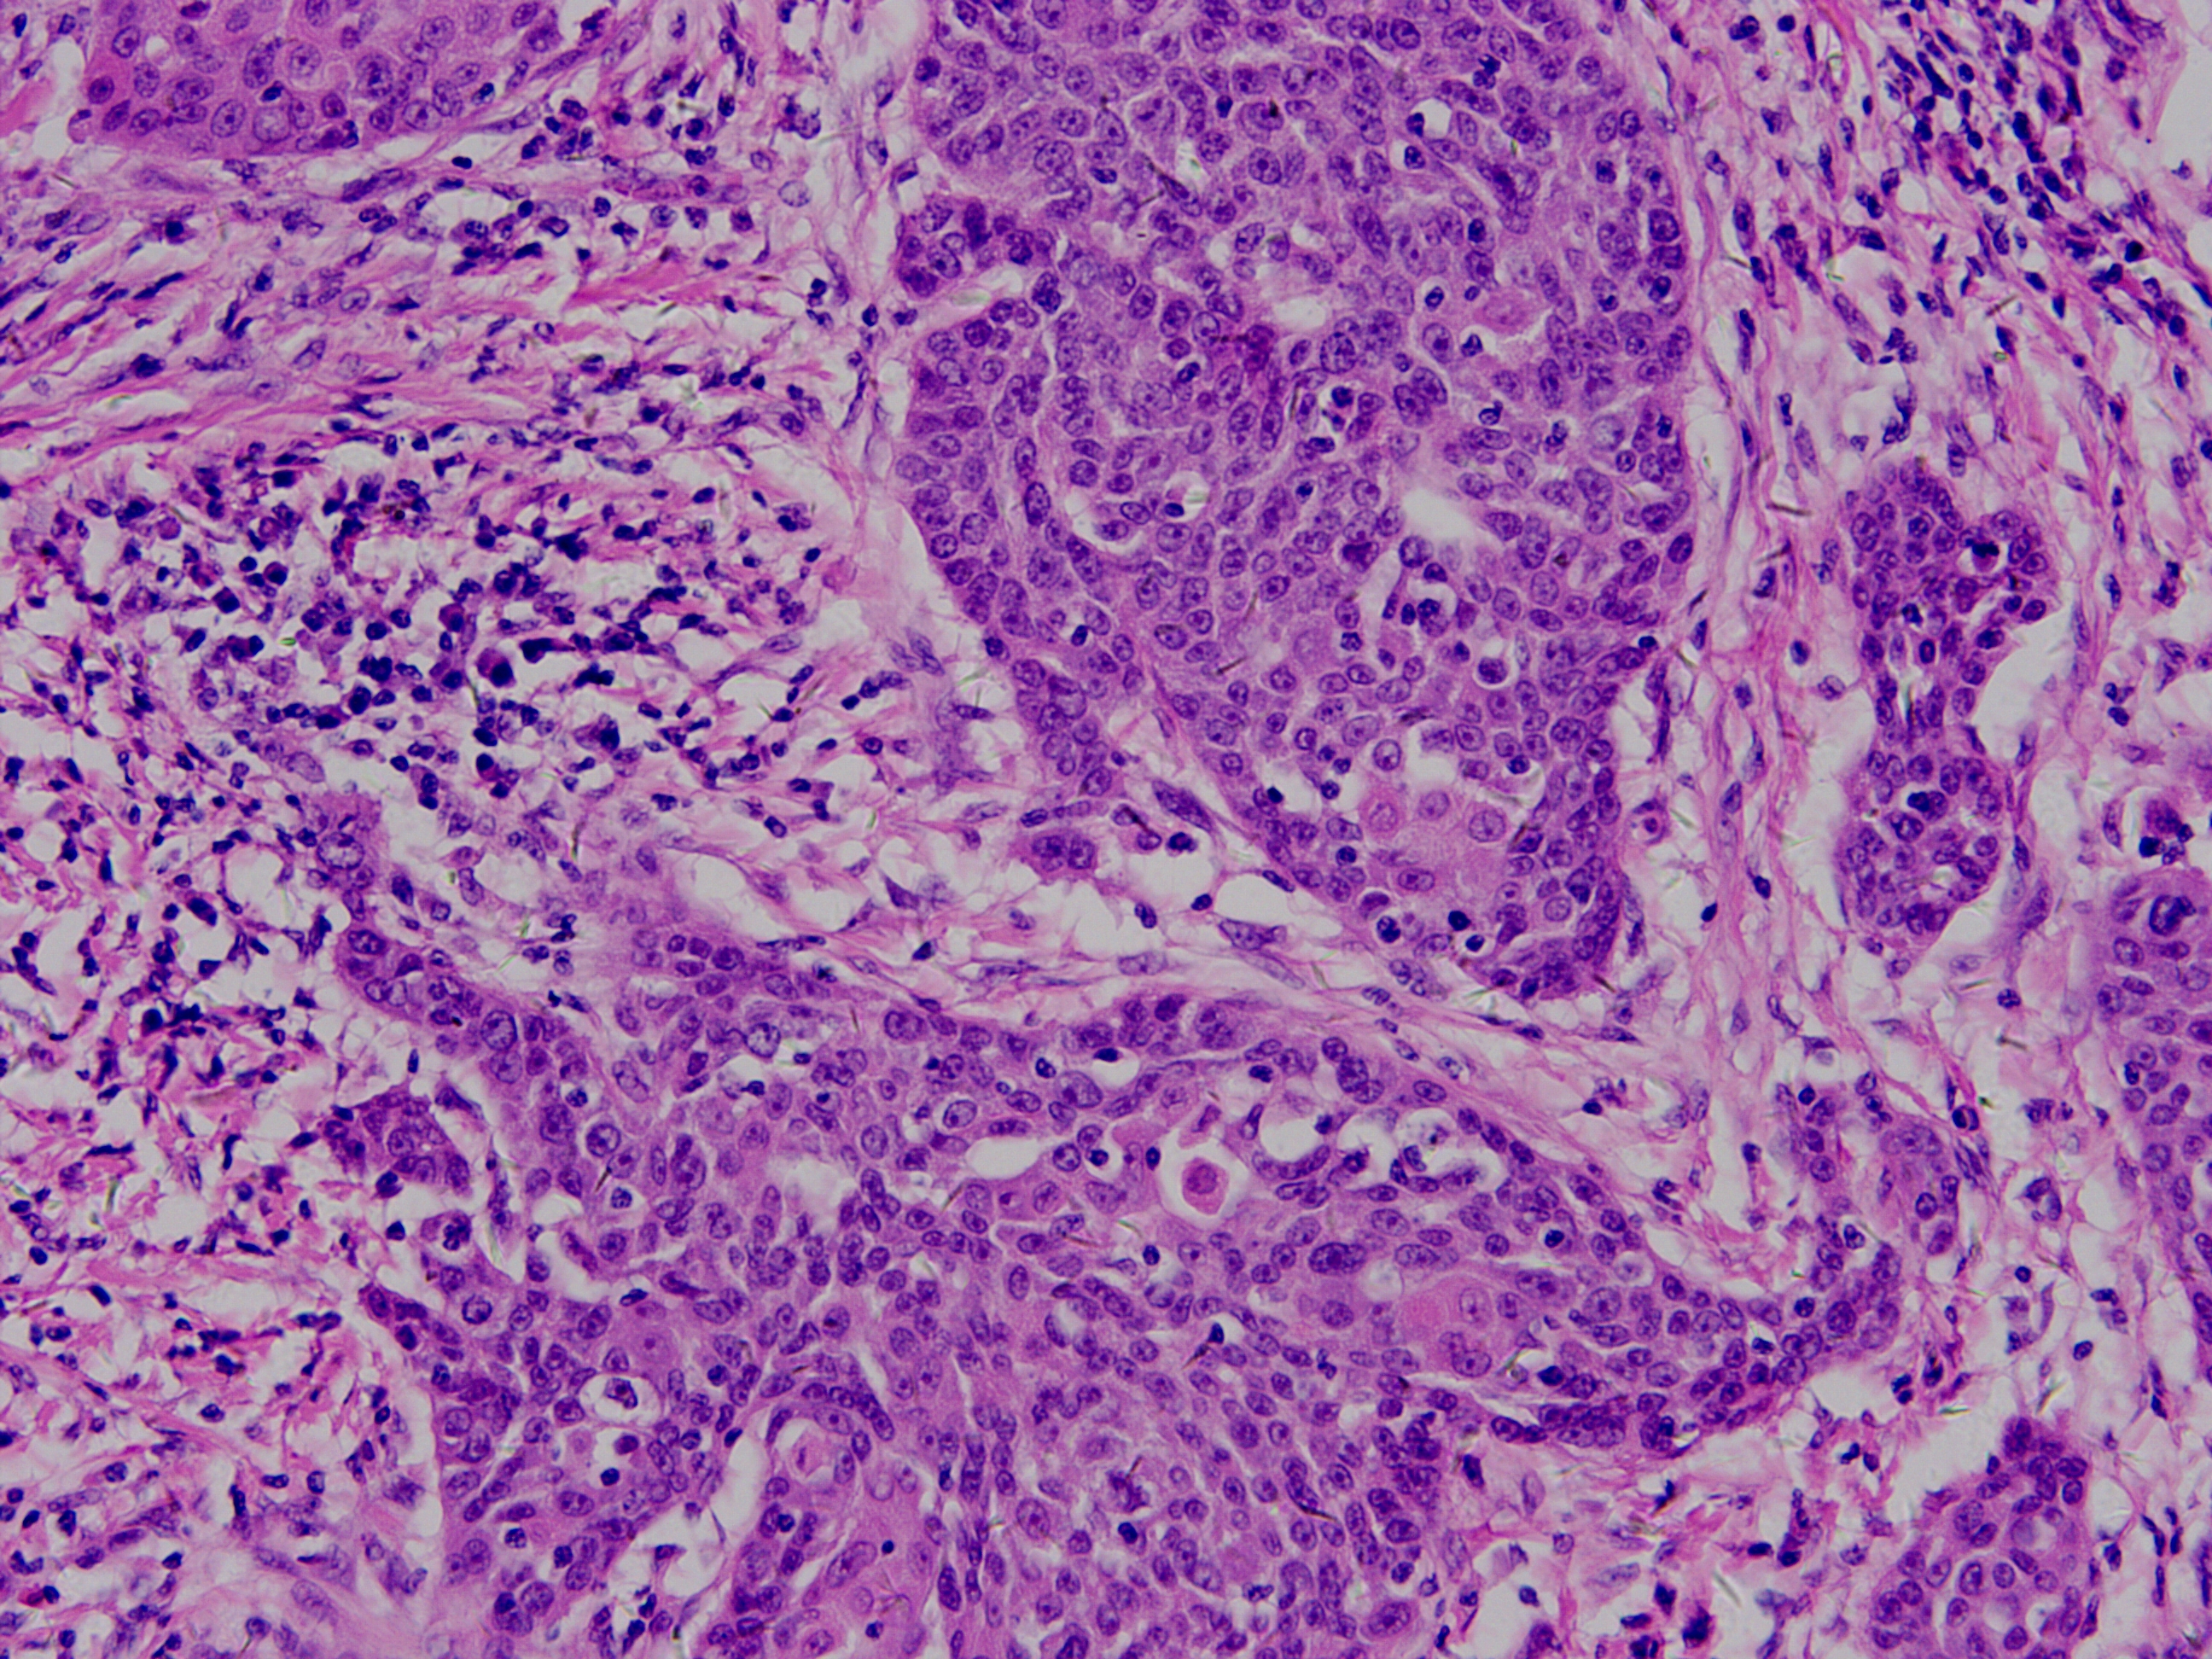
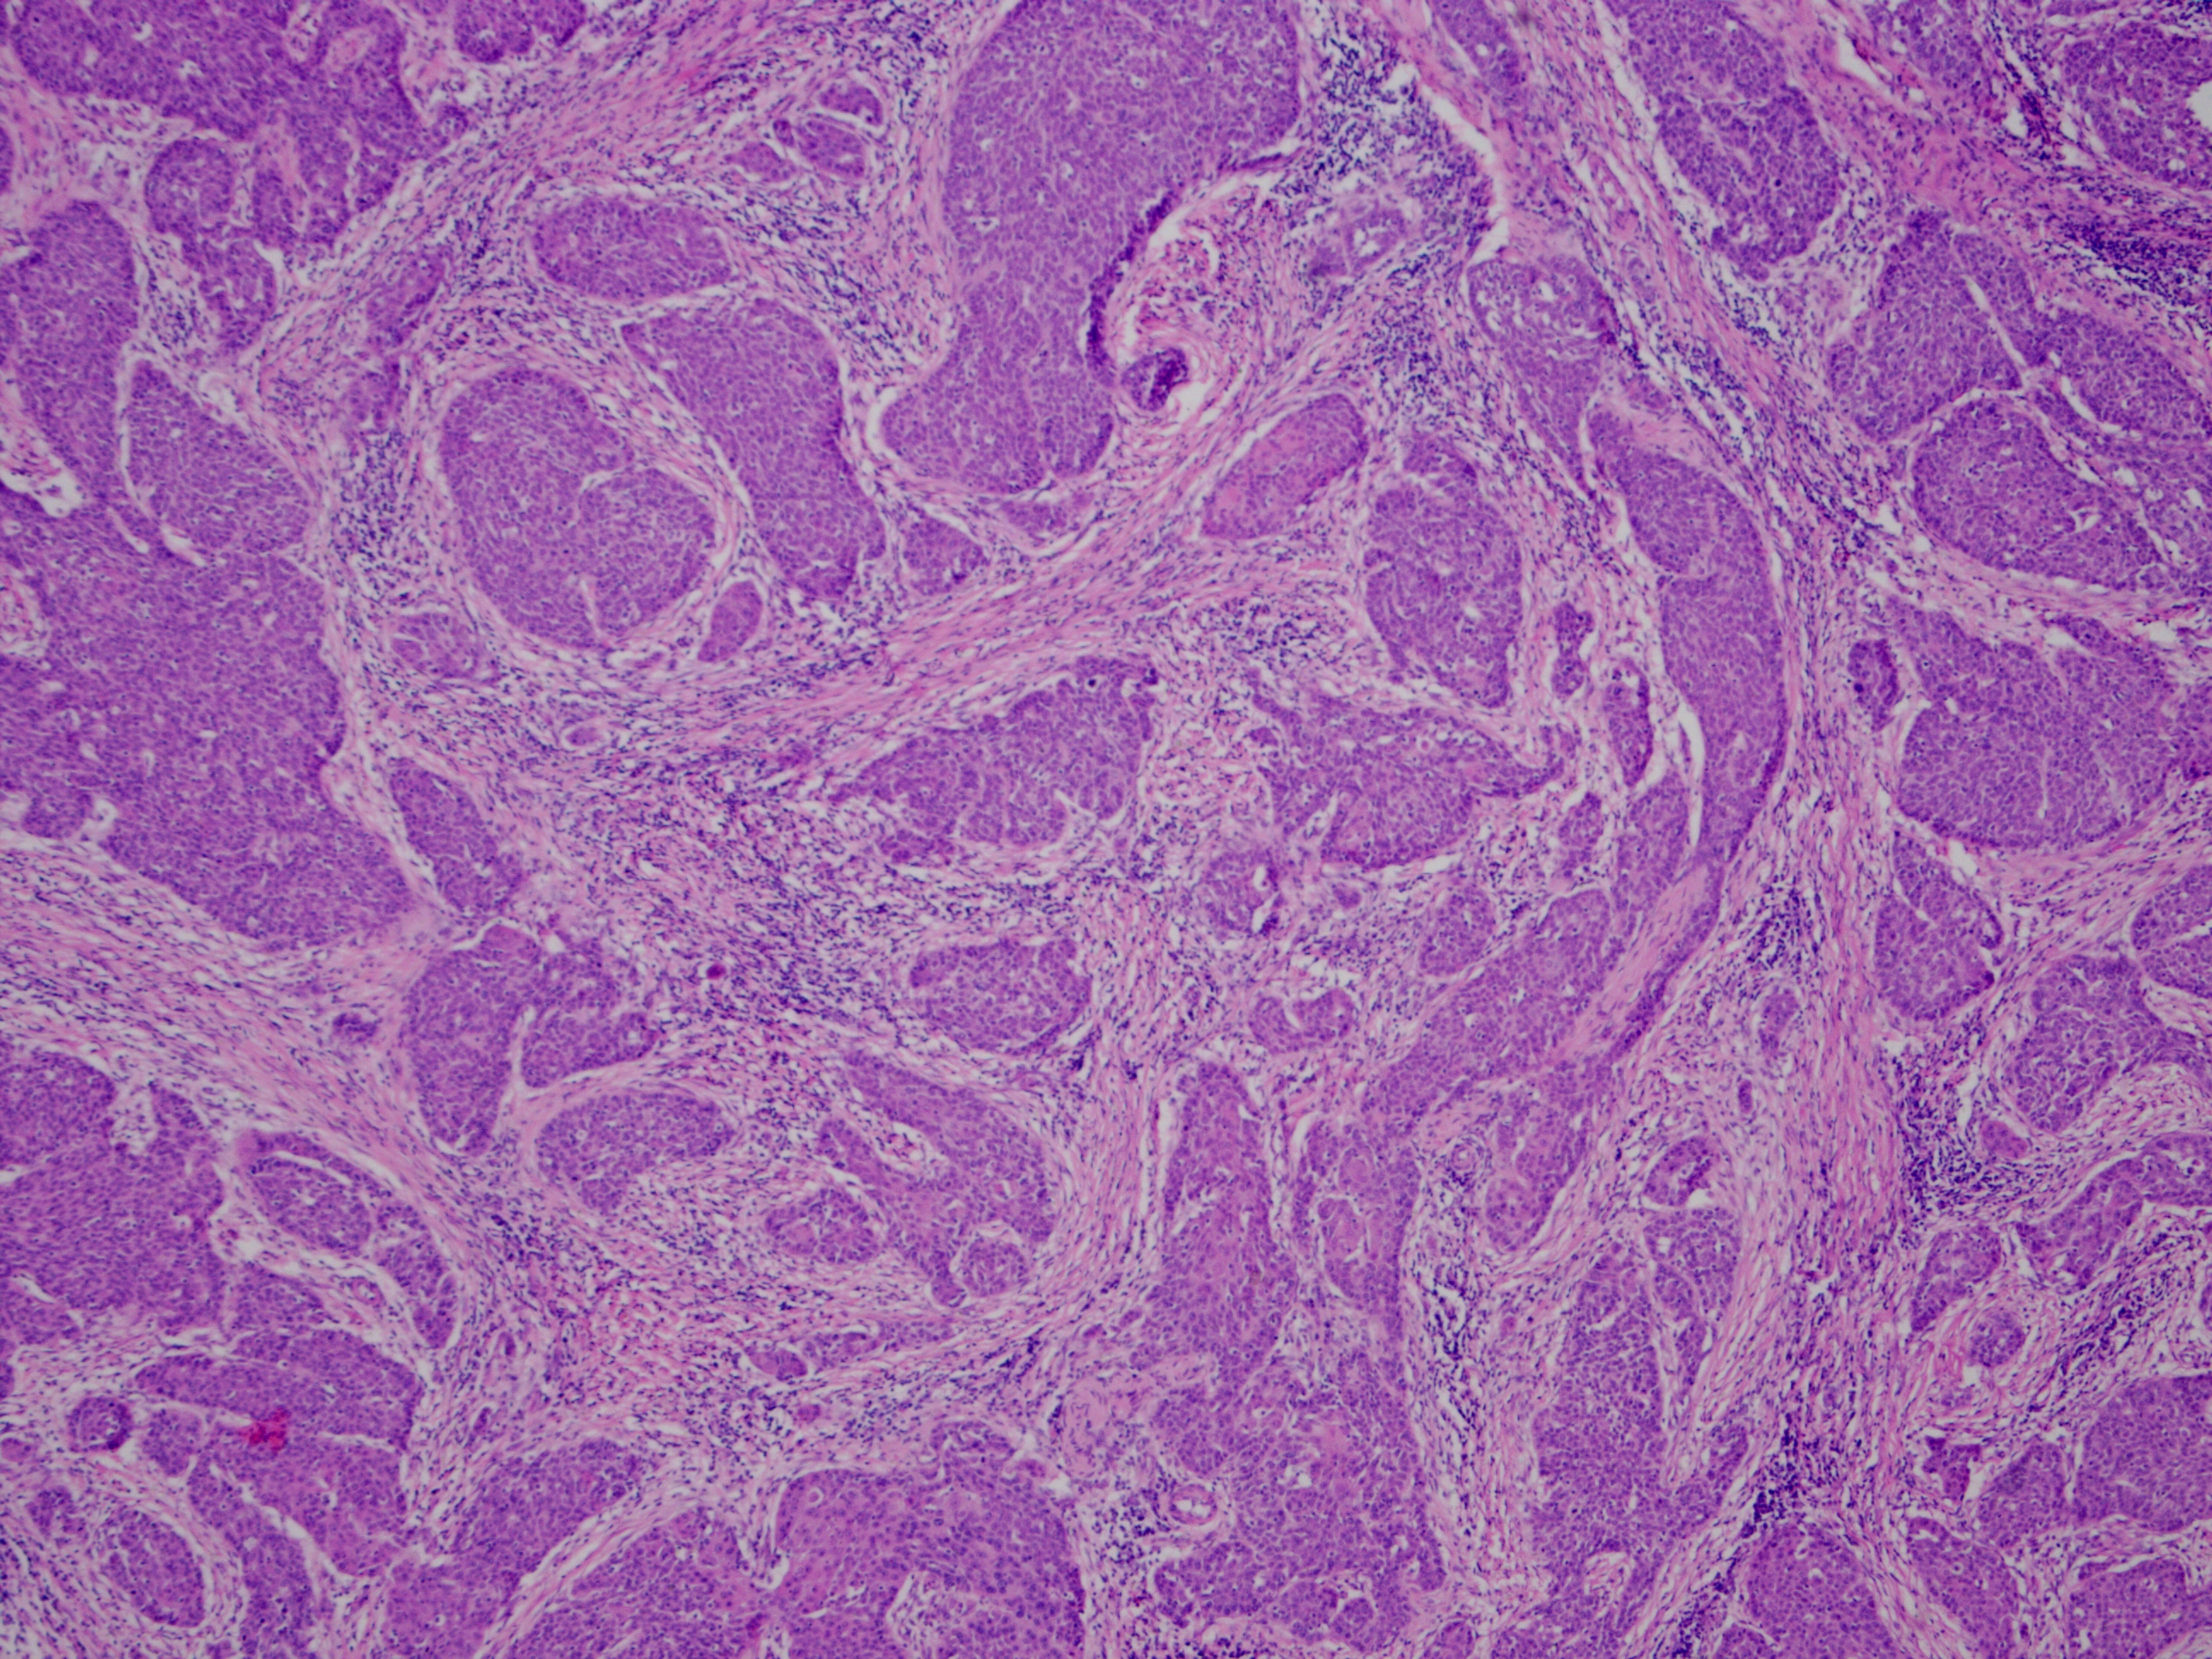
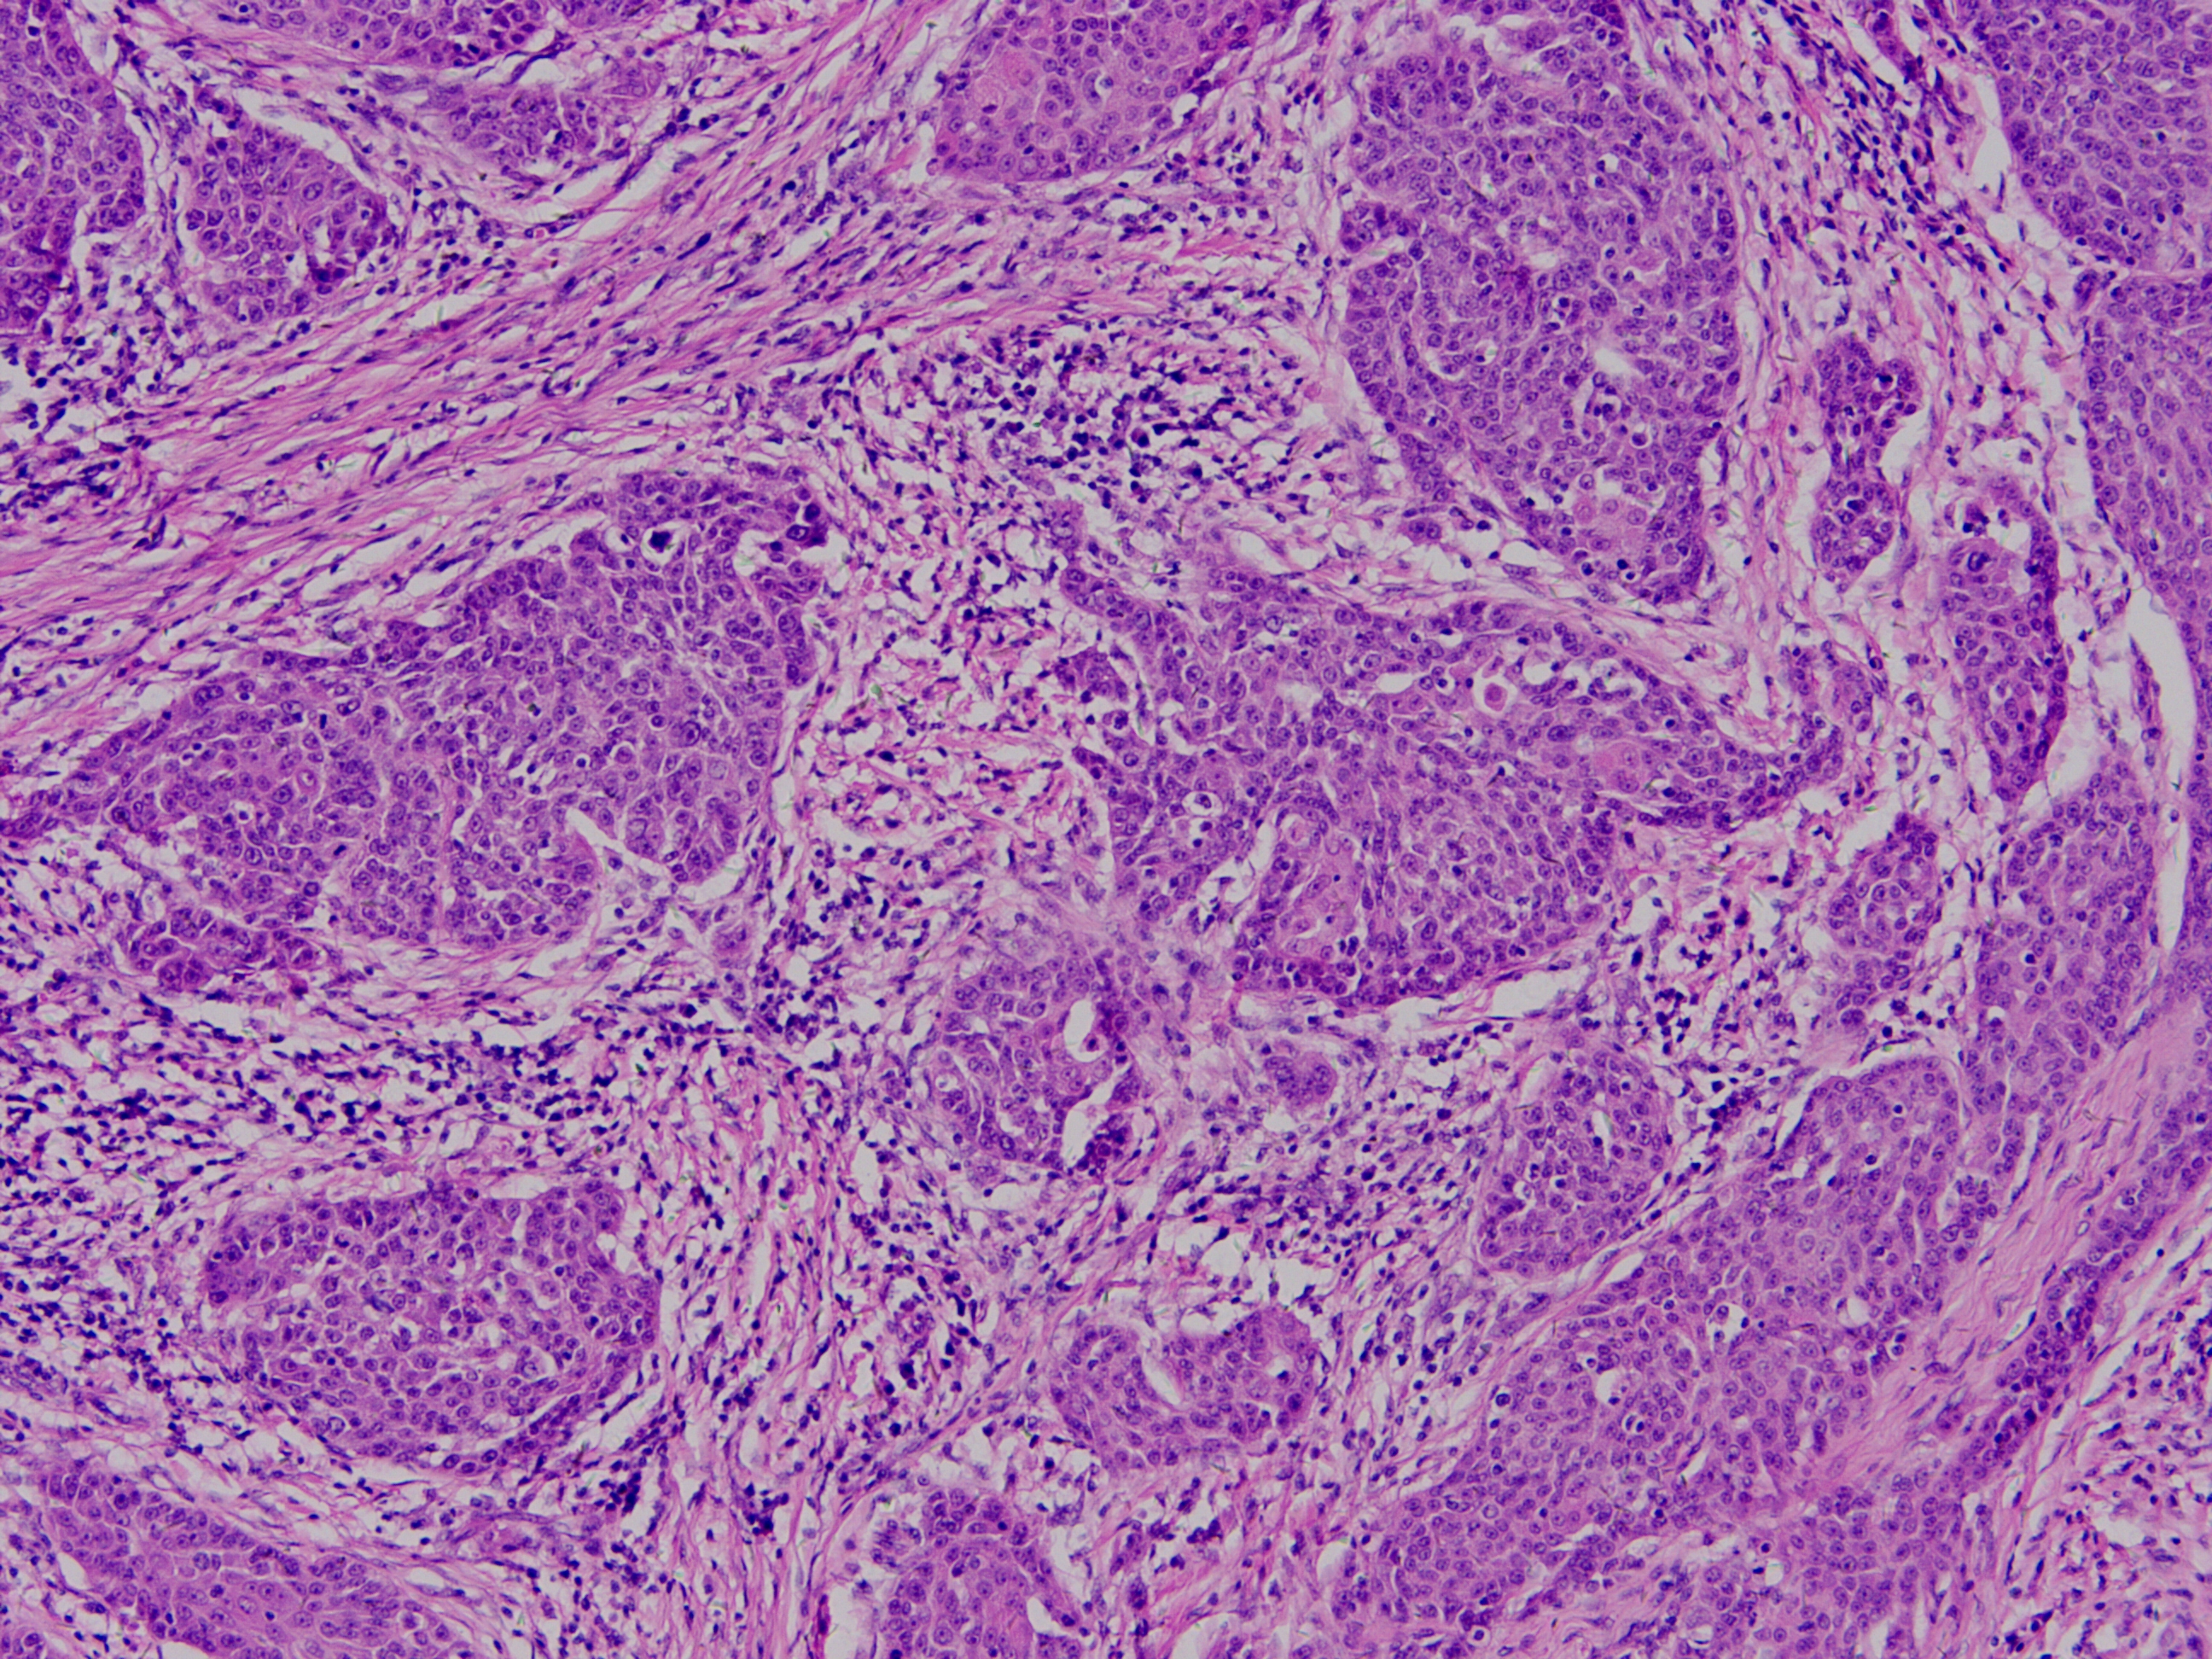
H&E section from the buccal mucosa showing the central part of the tumor at total magnifications of 200×, 40× and 100×, in that order.
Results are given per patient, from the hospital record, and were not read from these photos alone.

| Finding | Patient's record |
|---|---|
| Diagnosis | oral squamous cell carcinoma |
| Differentiation | moderately differentiated |
| Perineural invasion | not recorded |
| Vascular invasion | not recorded |
| Lymph node metastasis | present |
| Resection margin | clear of tumor |